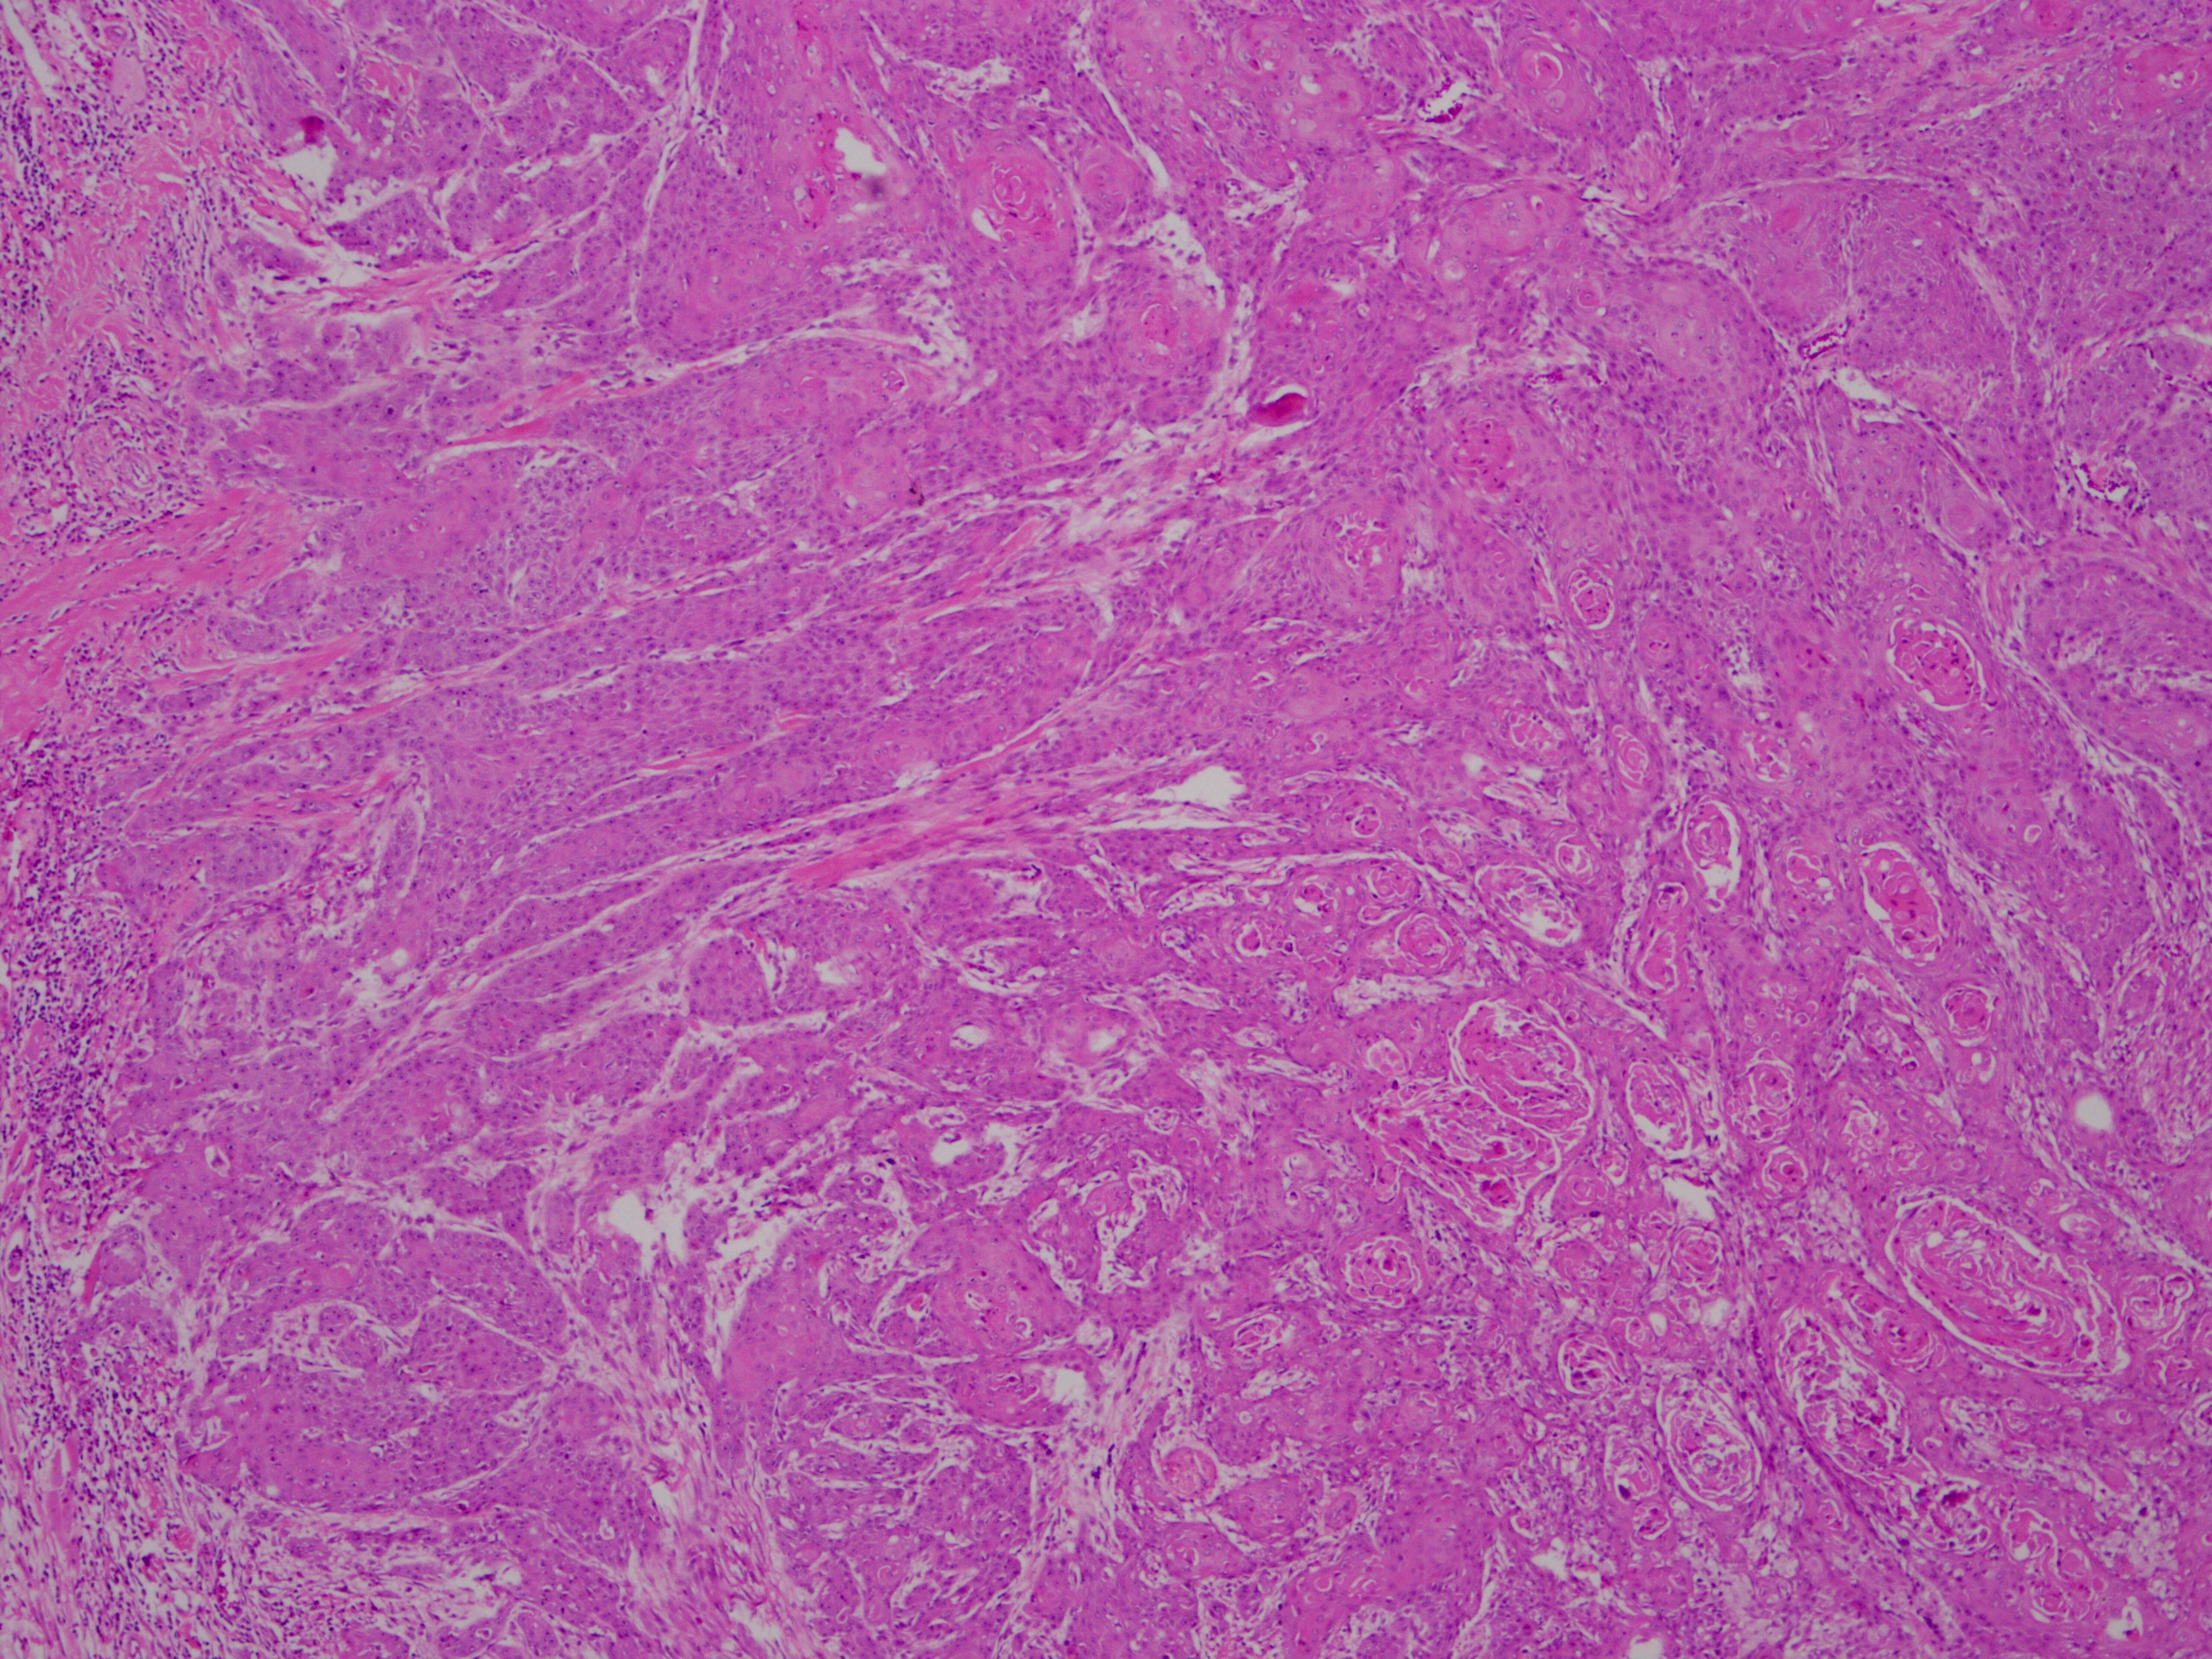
Figure 1. H&E, ×40.
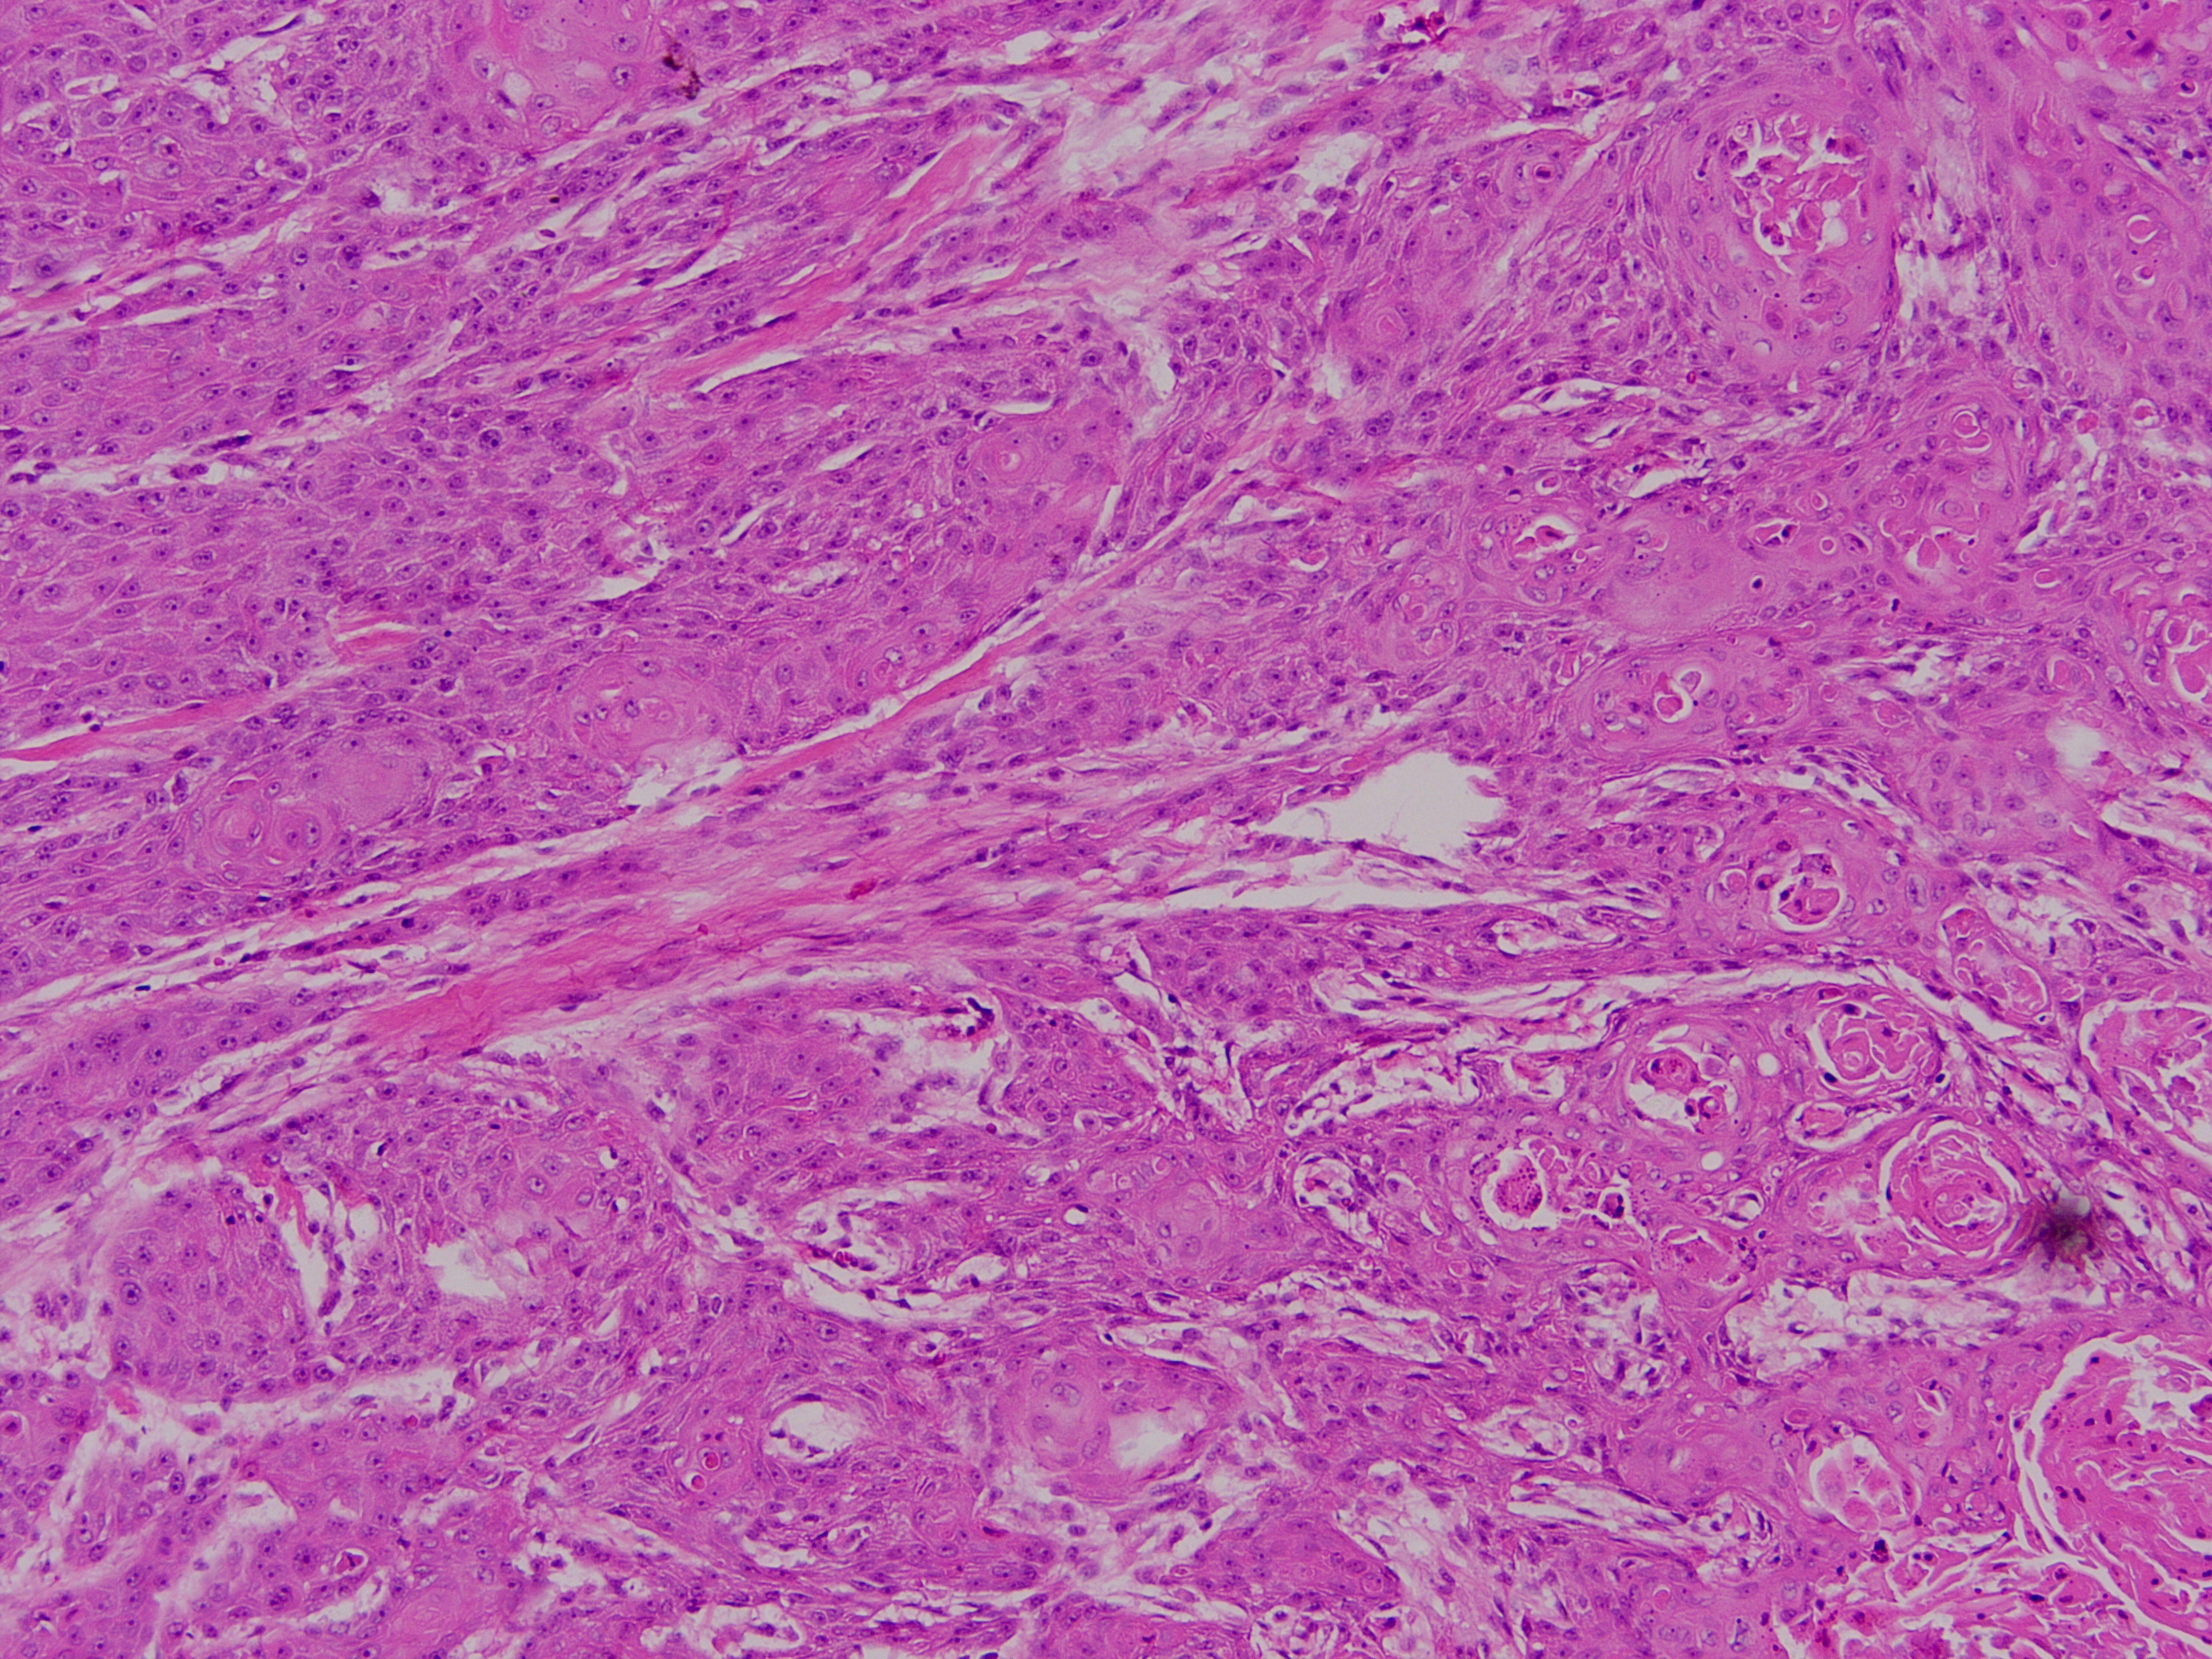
Figure 2. H&E, ×100.
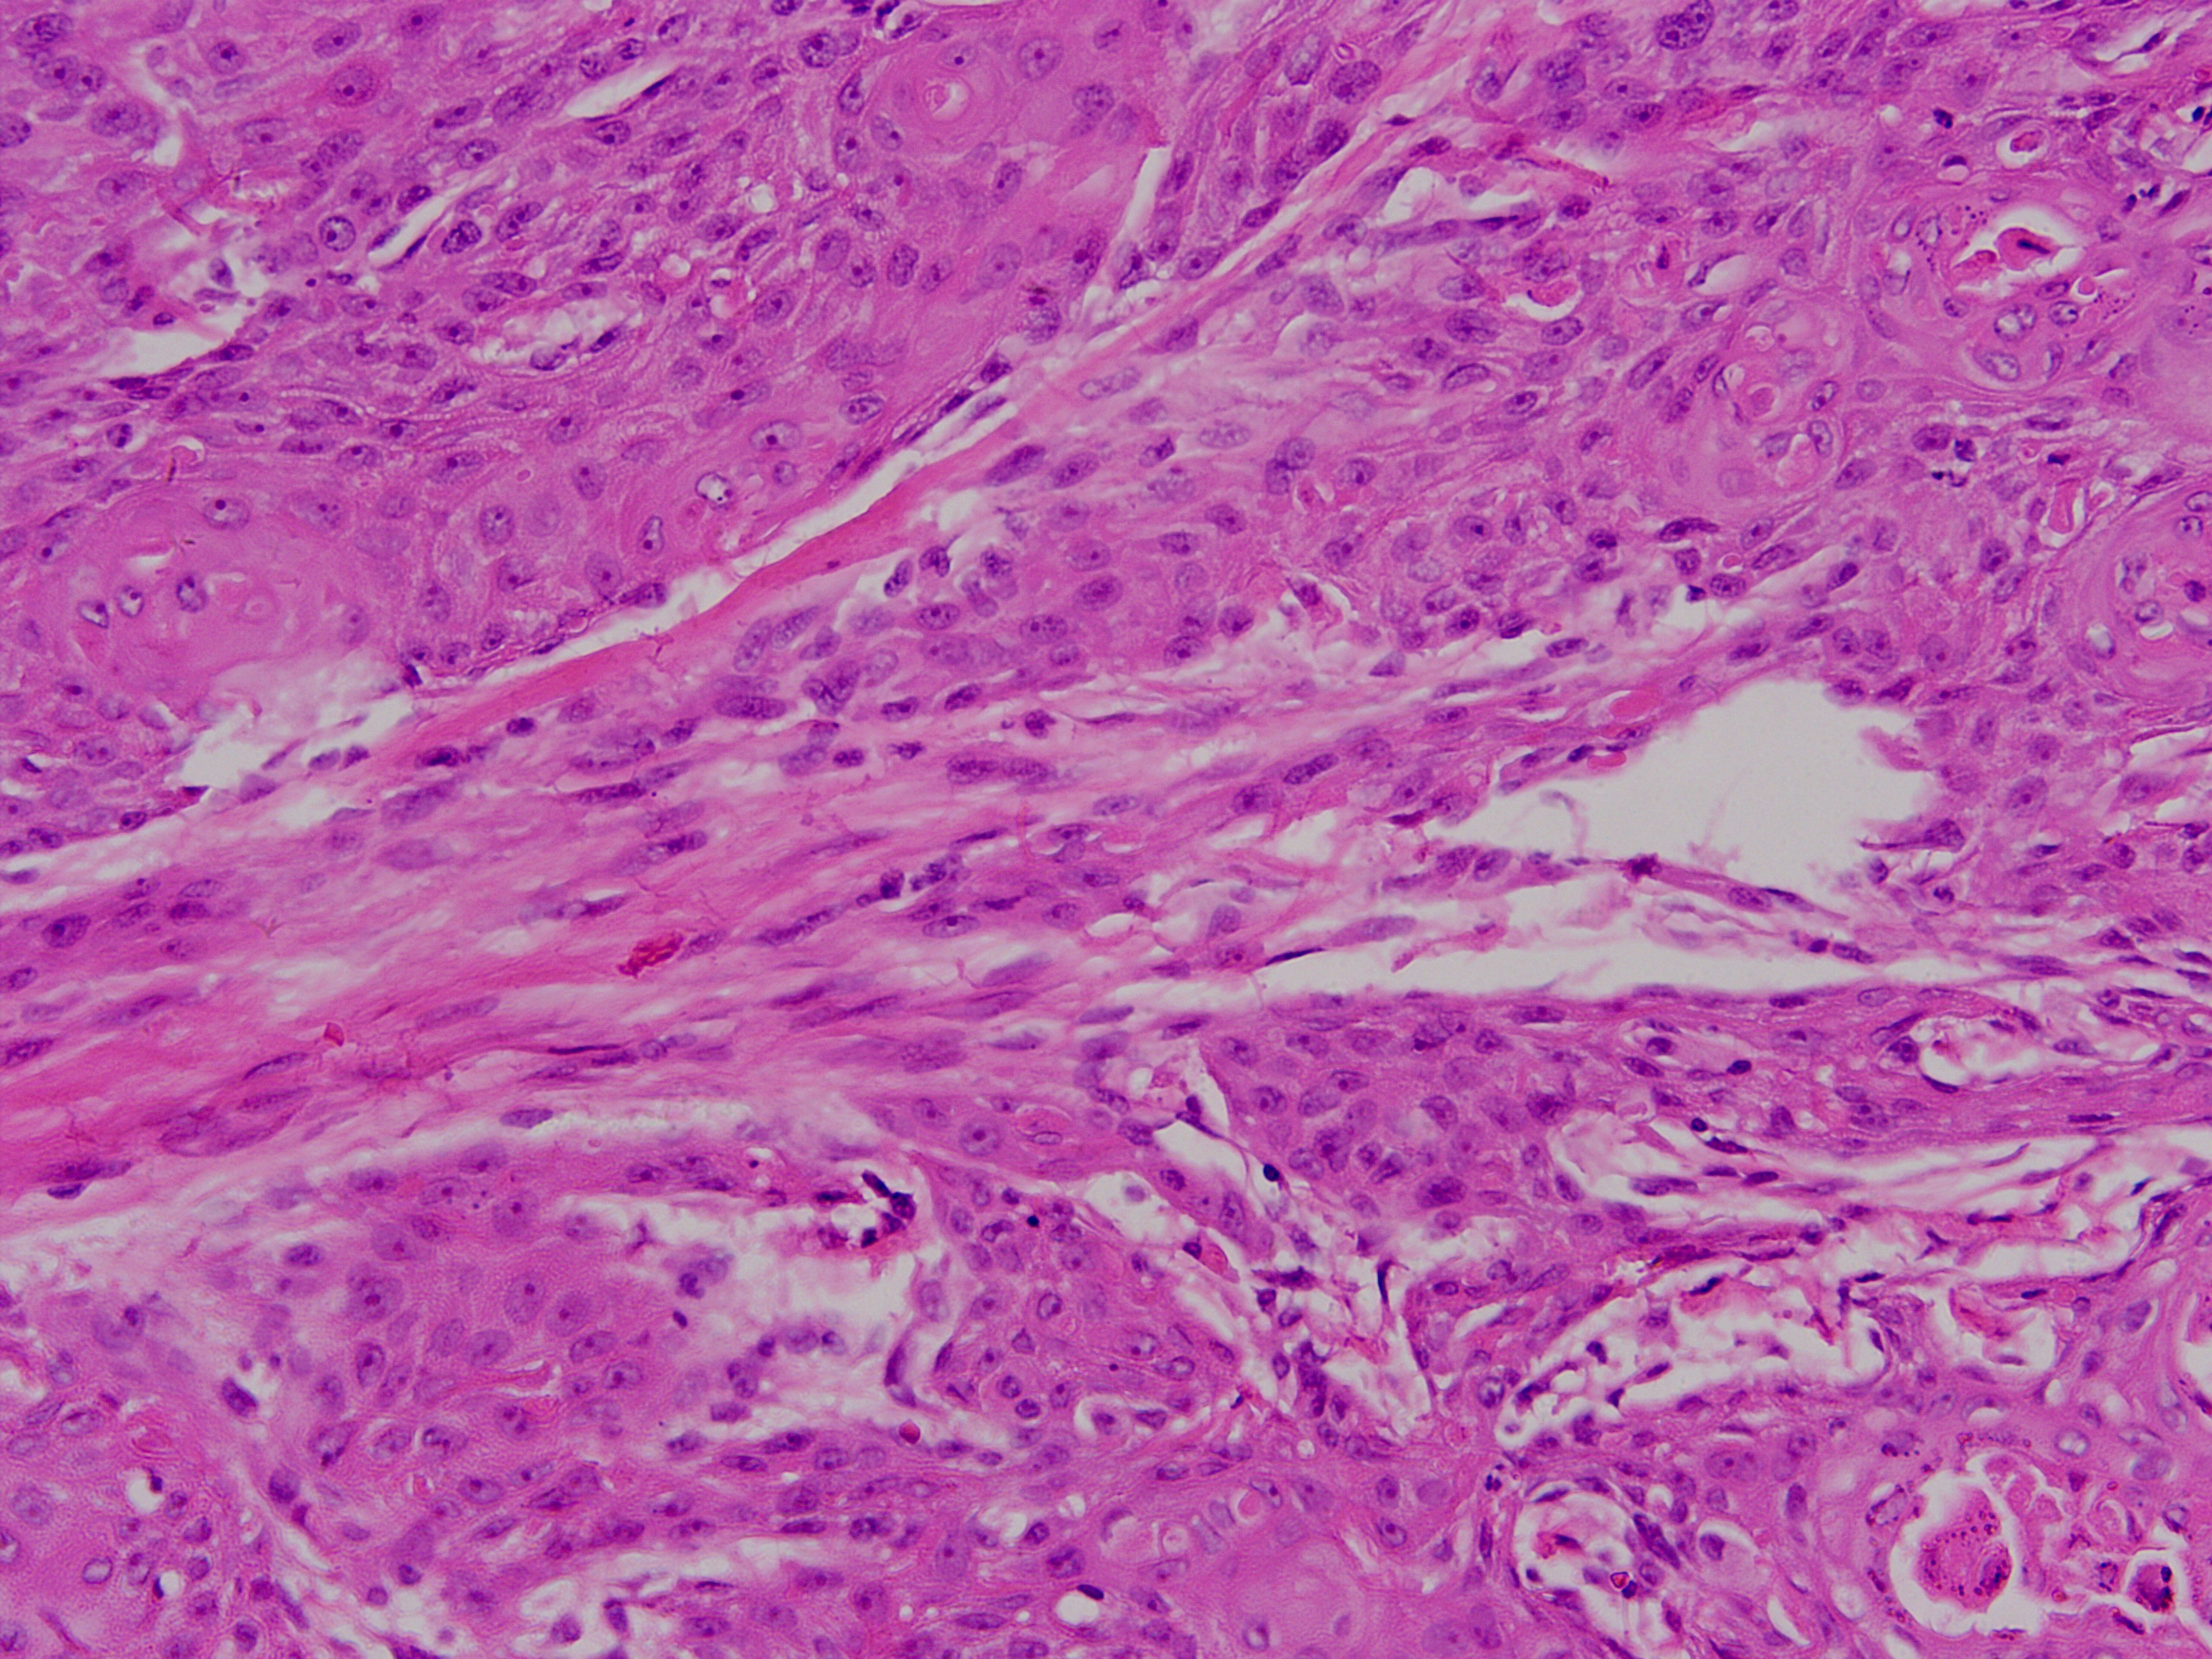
Figure 3. H&E, ×200.
Three views of one area: a lesion removed from the tongue, stained with H&E, showing the core of the tumor.
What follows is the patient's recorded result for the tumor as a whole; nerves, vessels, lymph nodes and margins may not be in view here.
Diagnosis: oral squamous cell carcinoma
Differentiation: moderately differentiated
Perineural invasion (PNI): yes
Intravascular tumor emboli: none recorded
Regional lymph node metastasis: yes
Surgical margin: clear of tumor